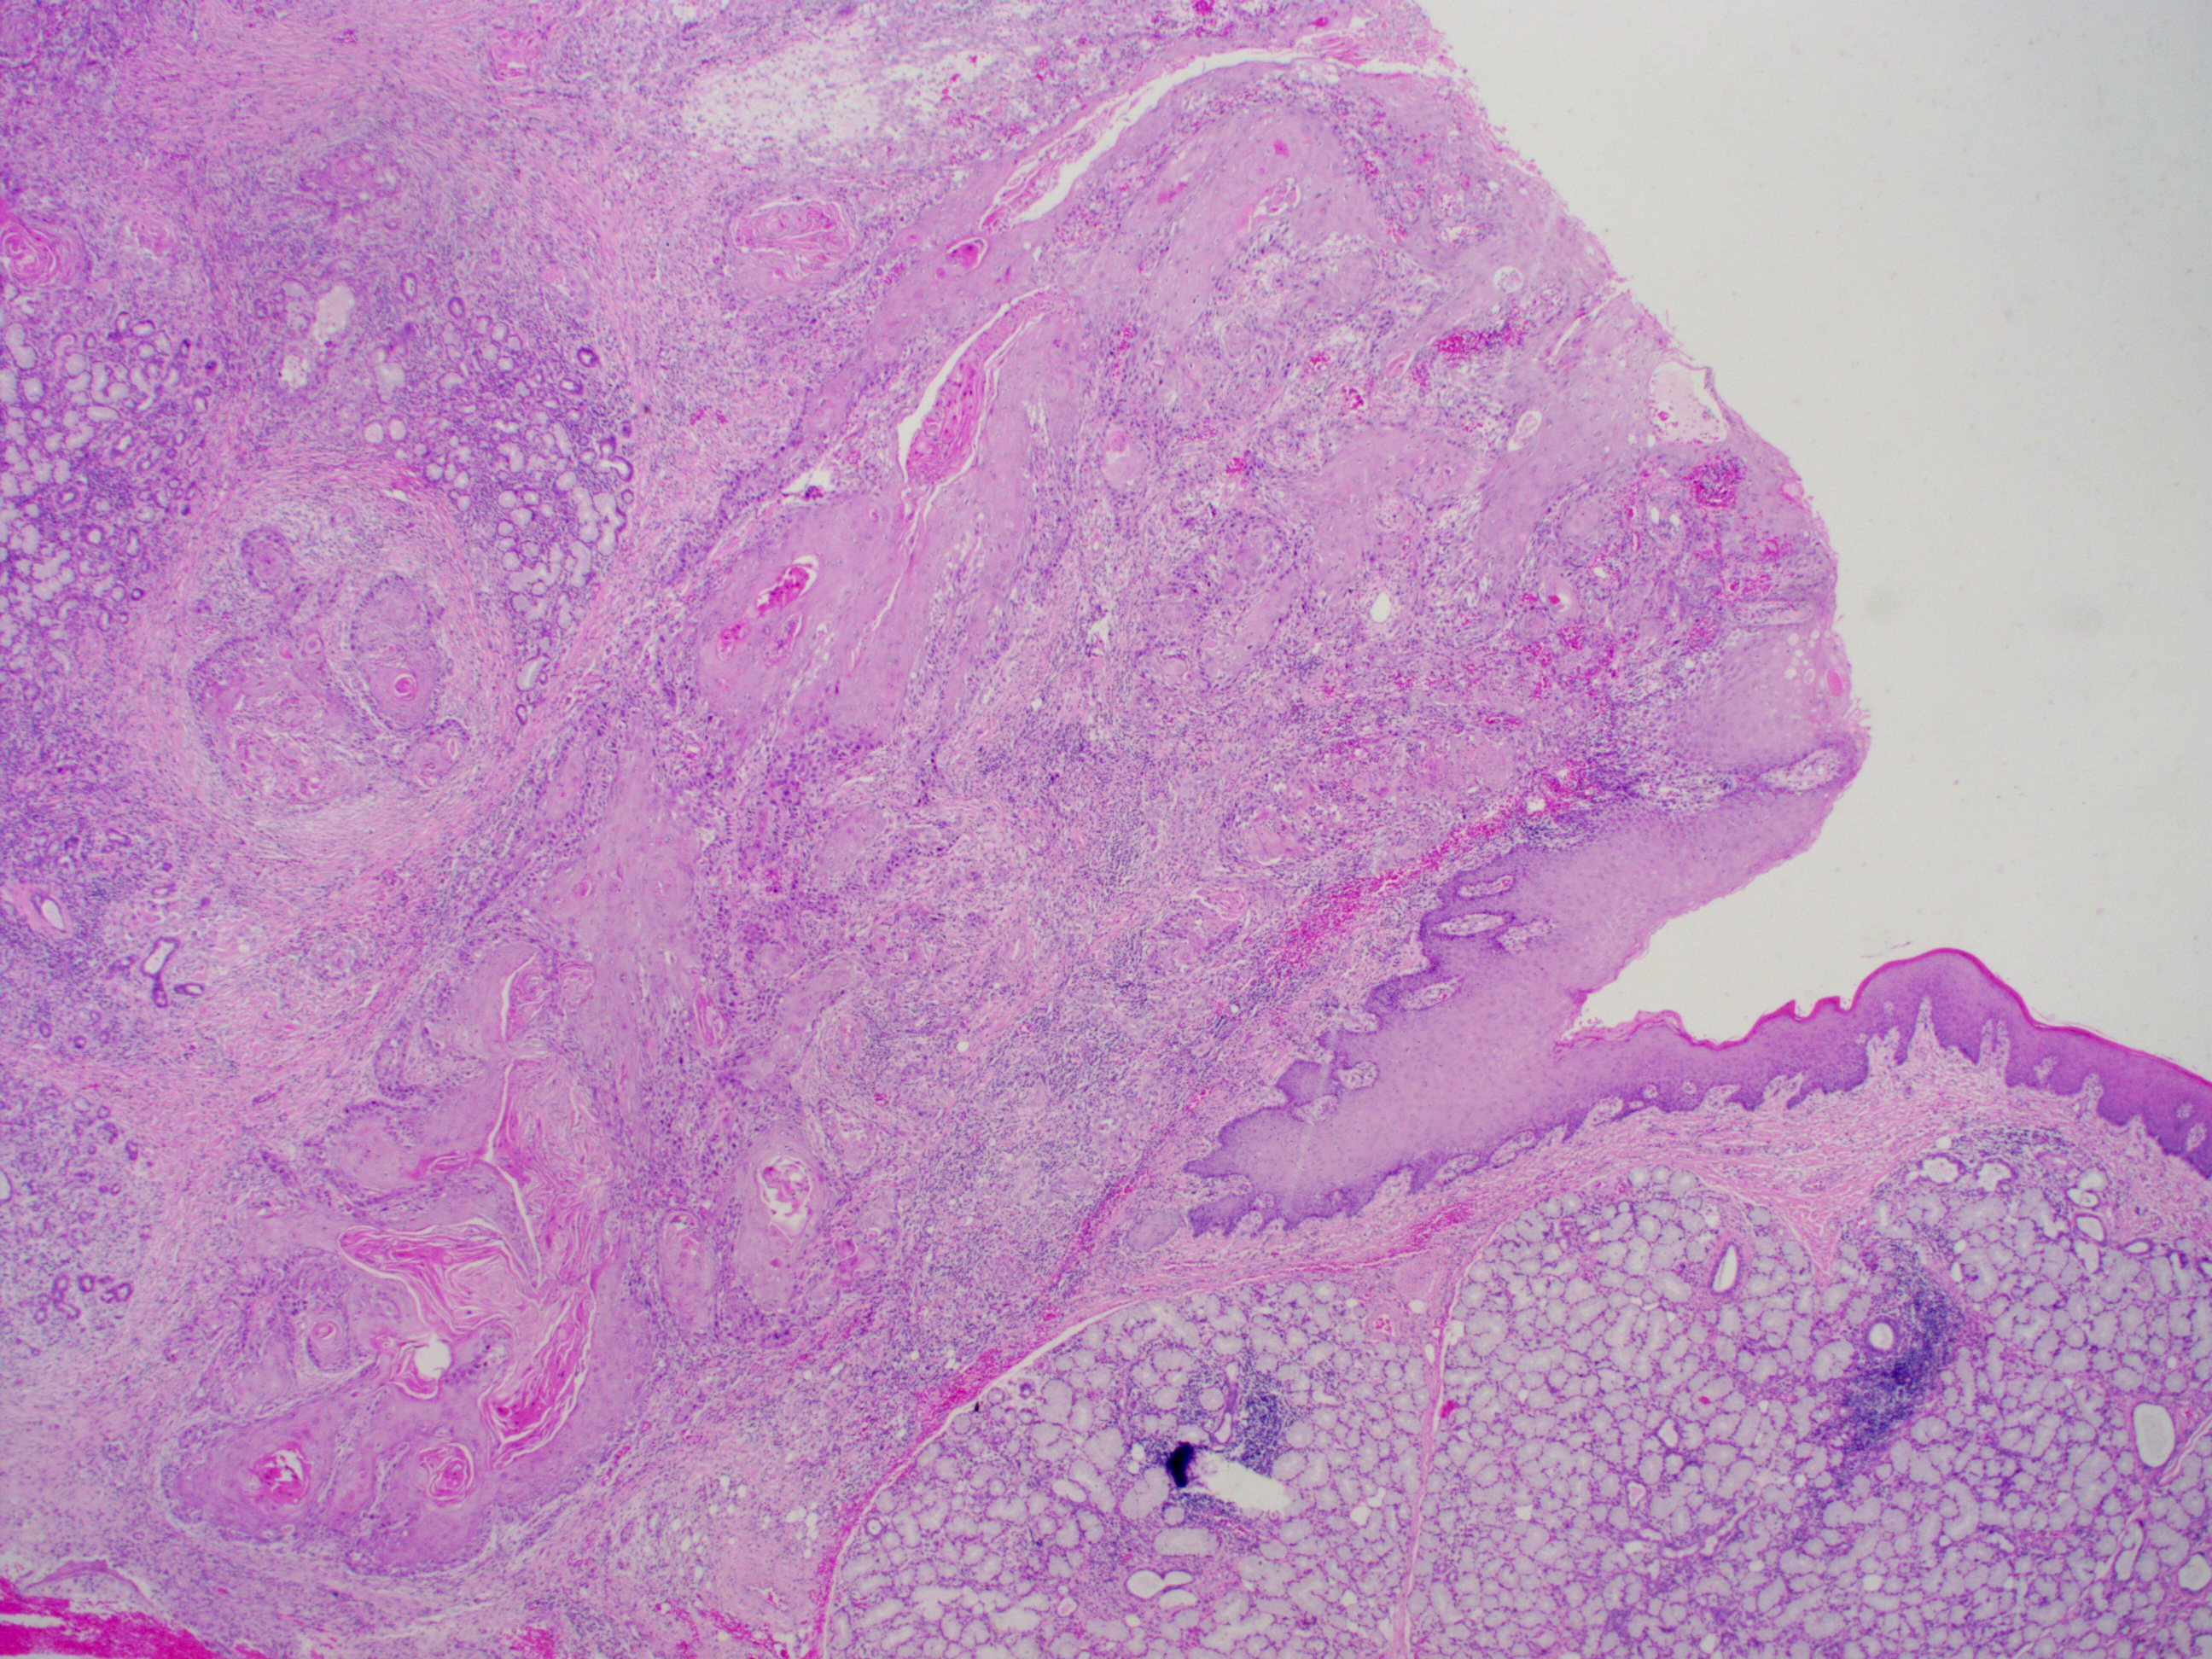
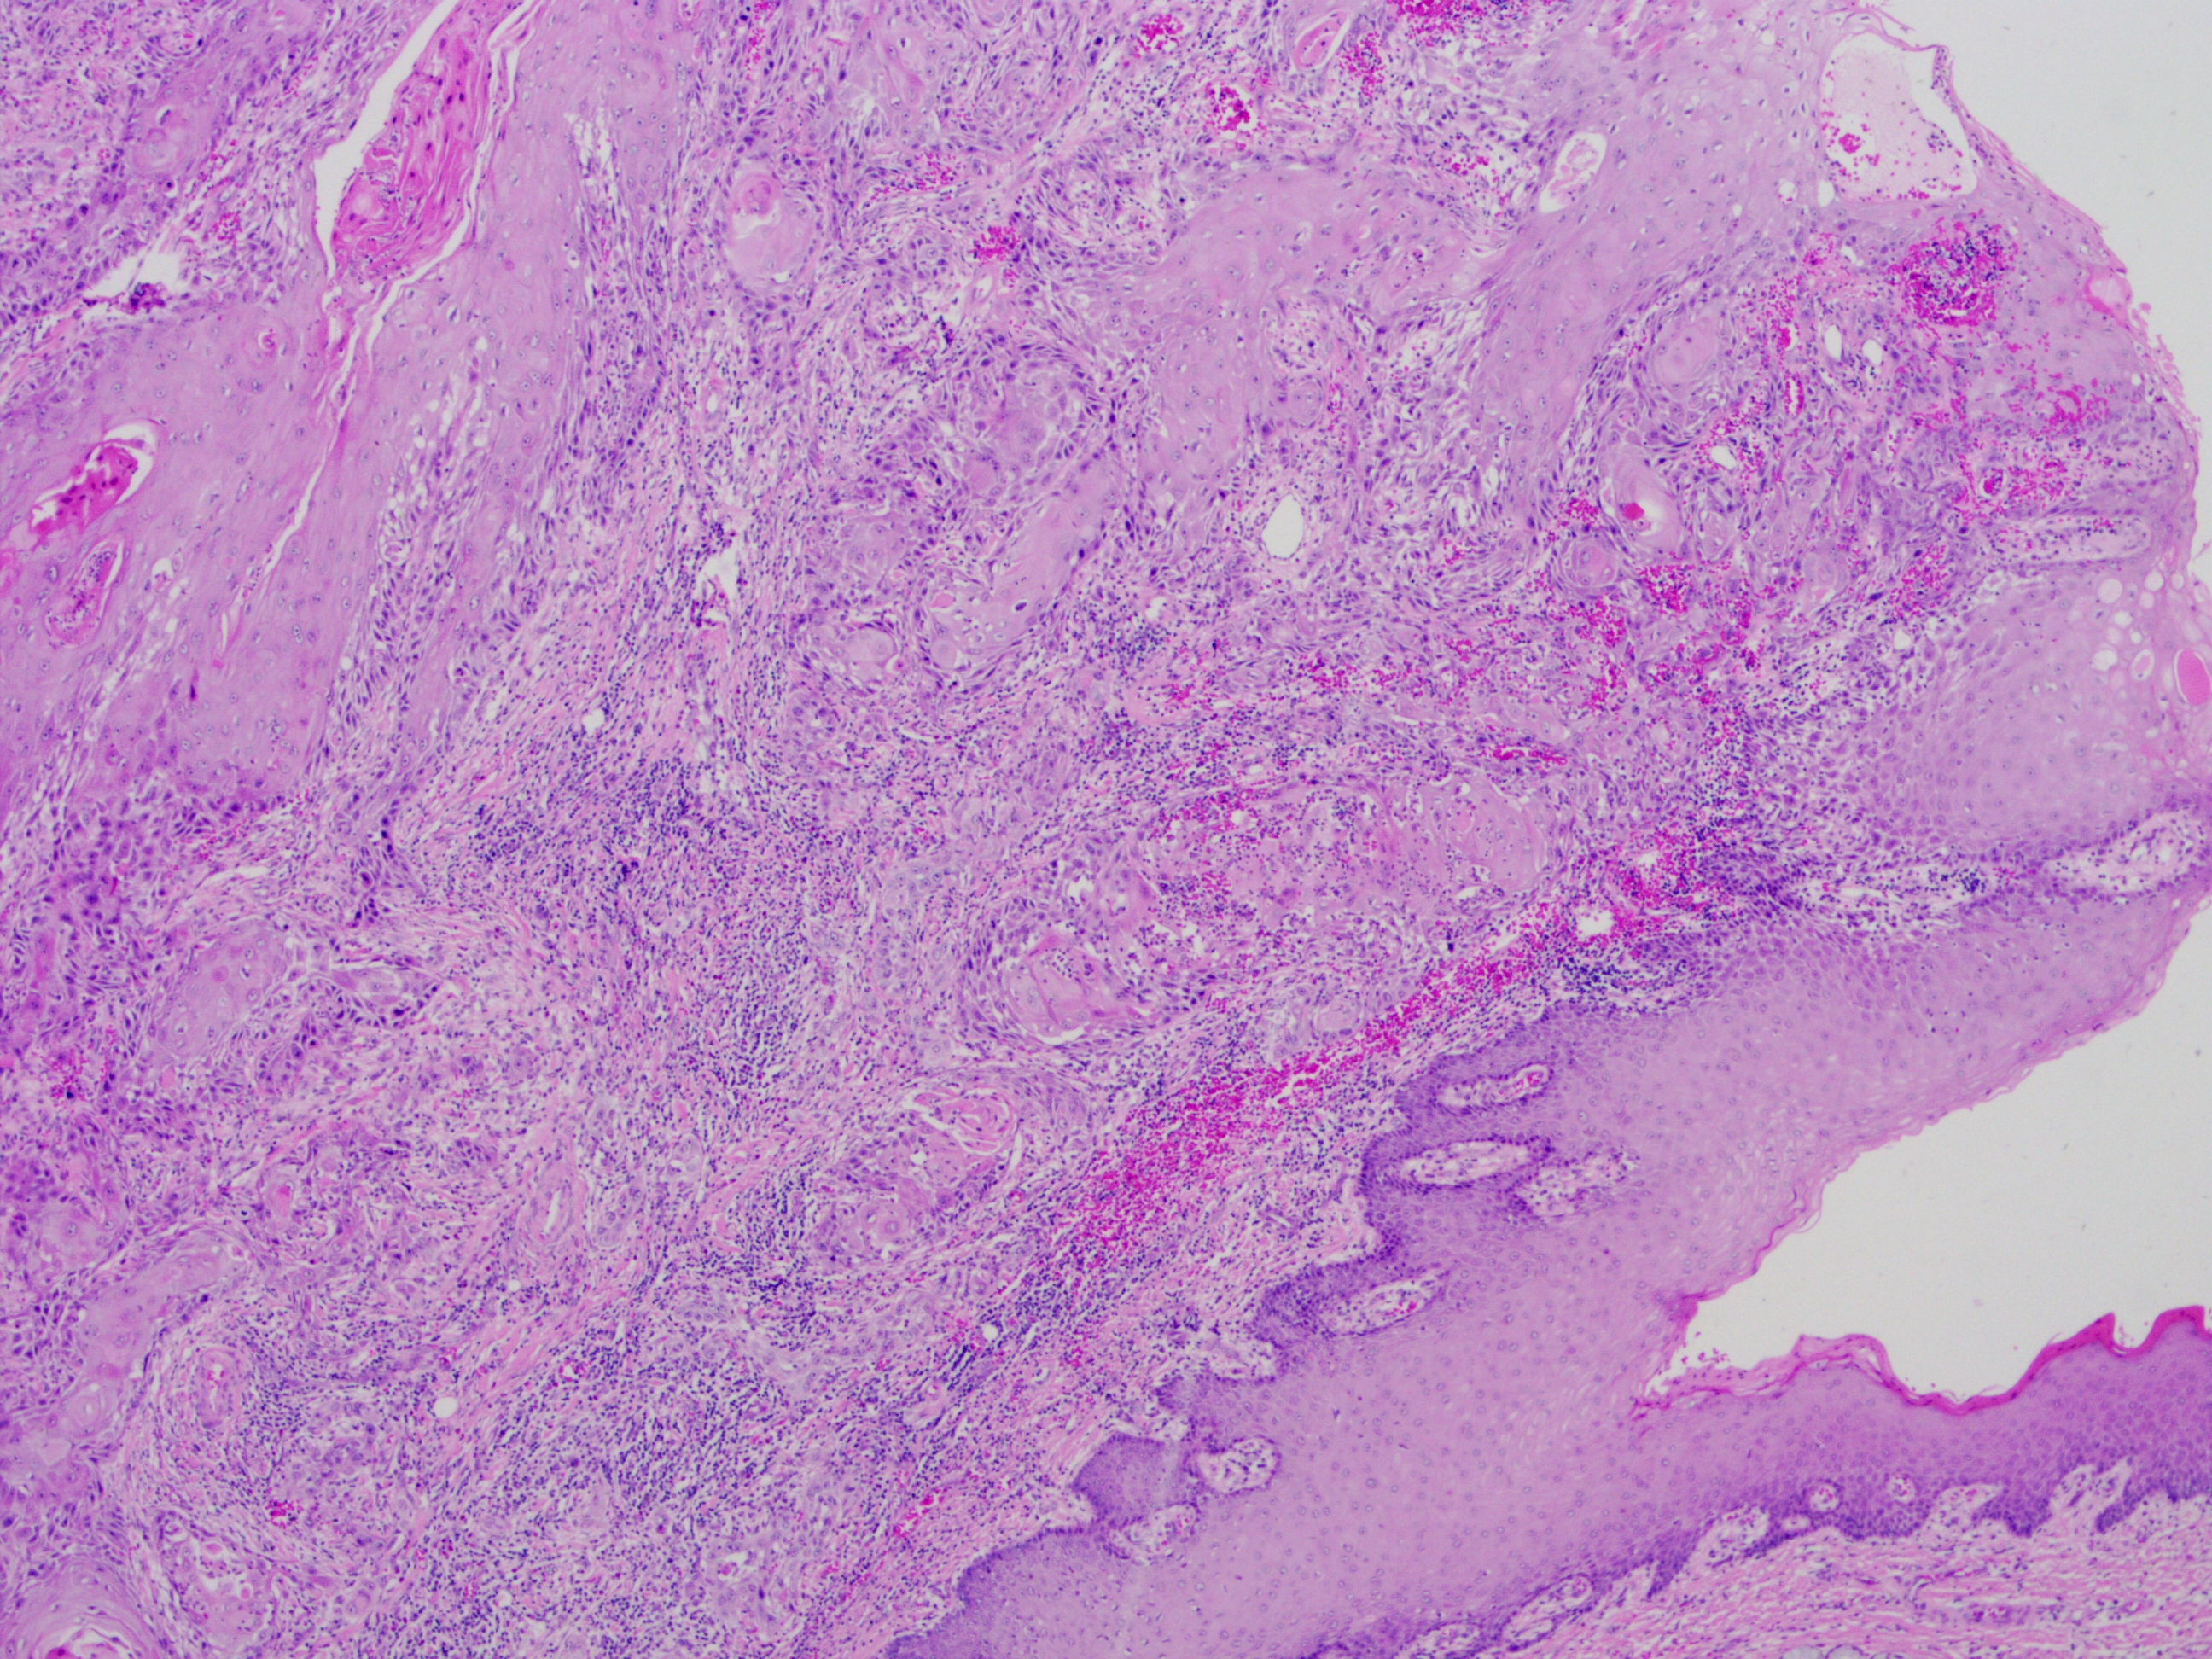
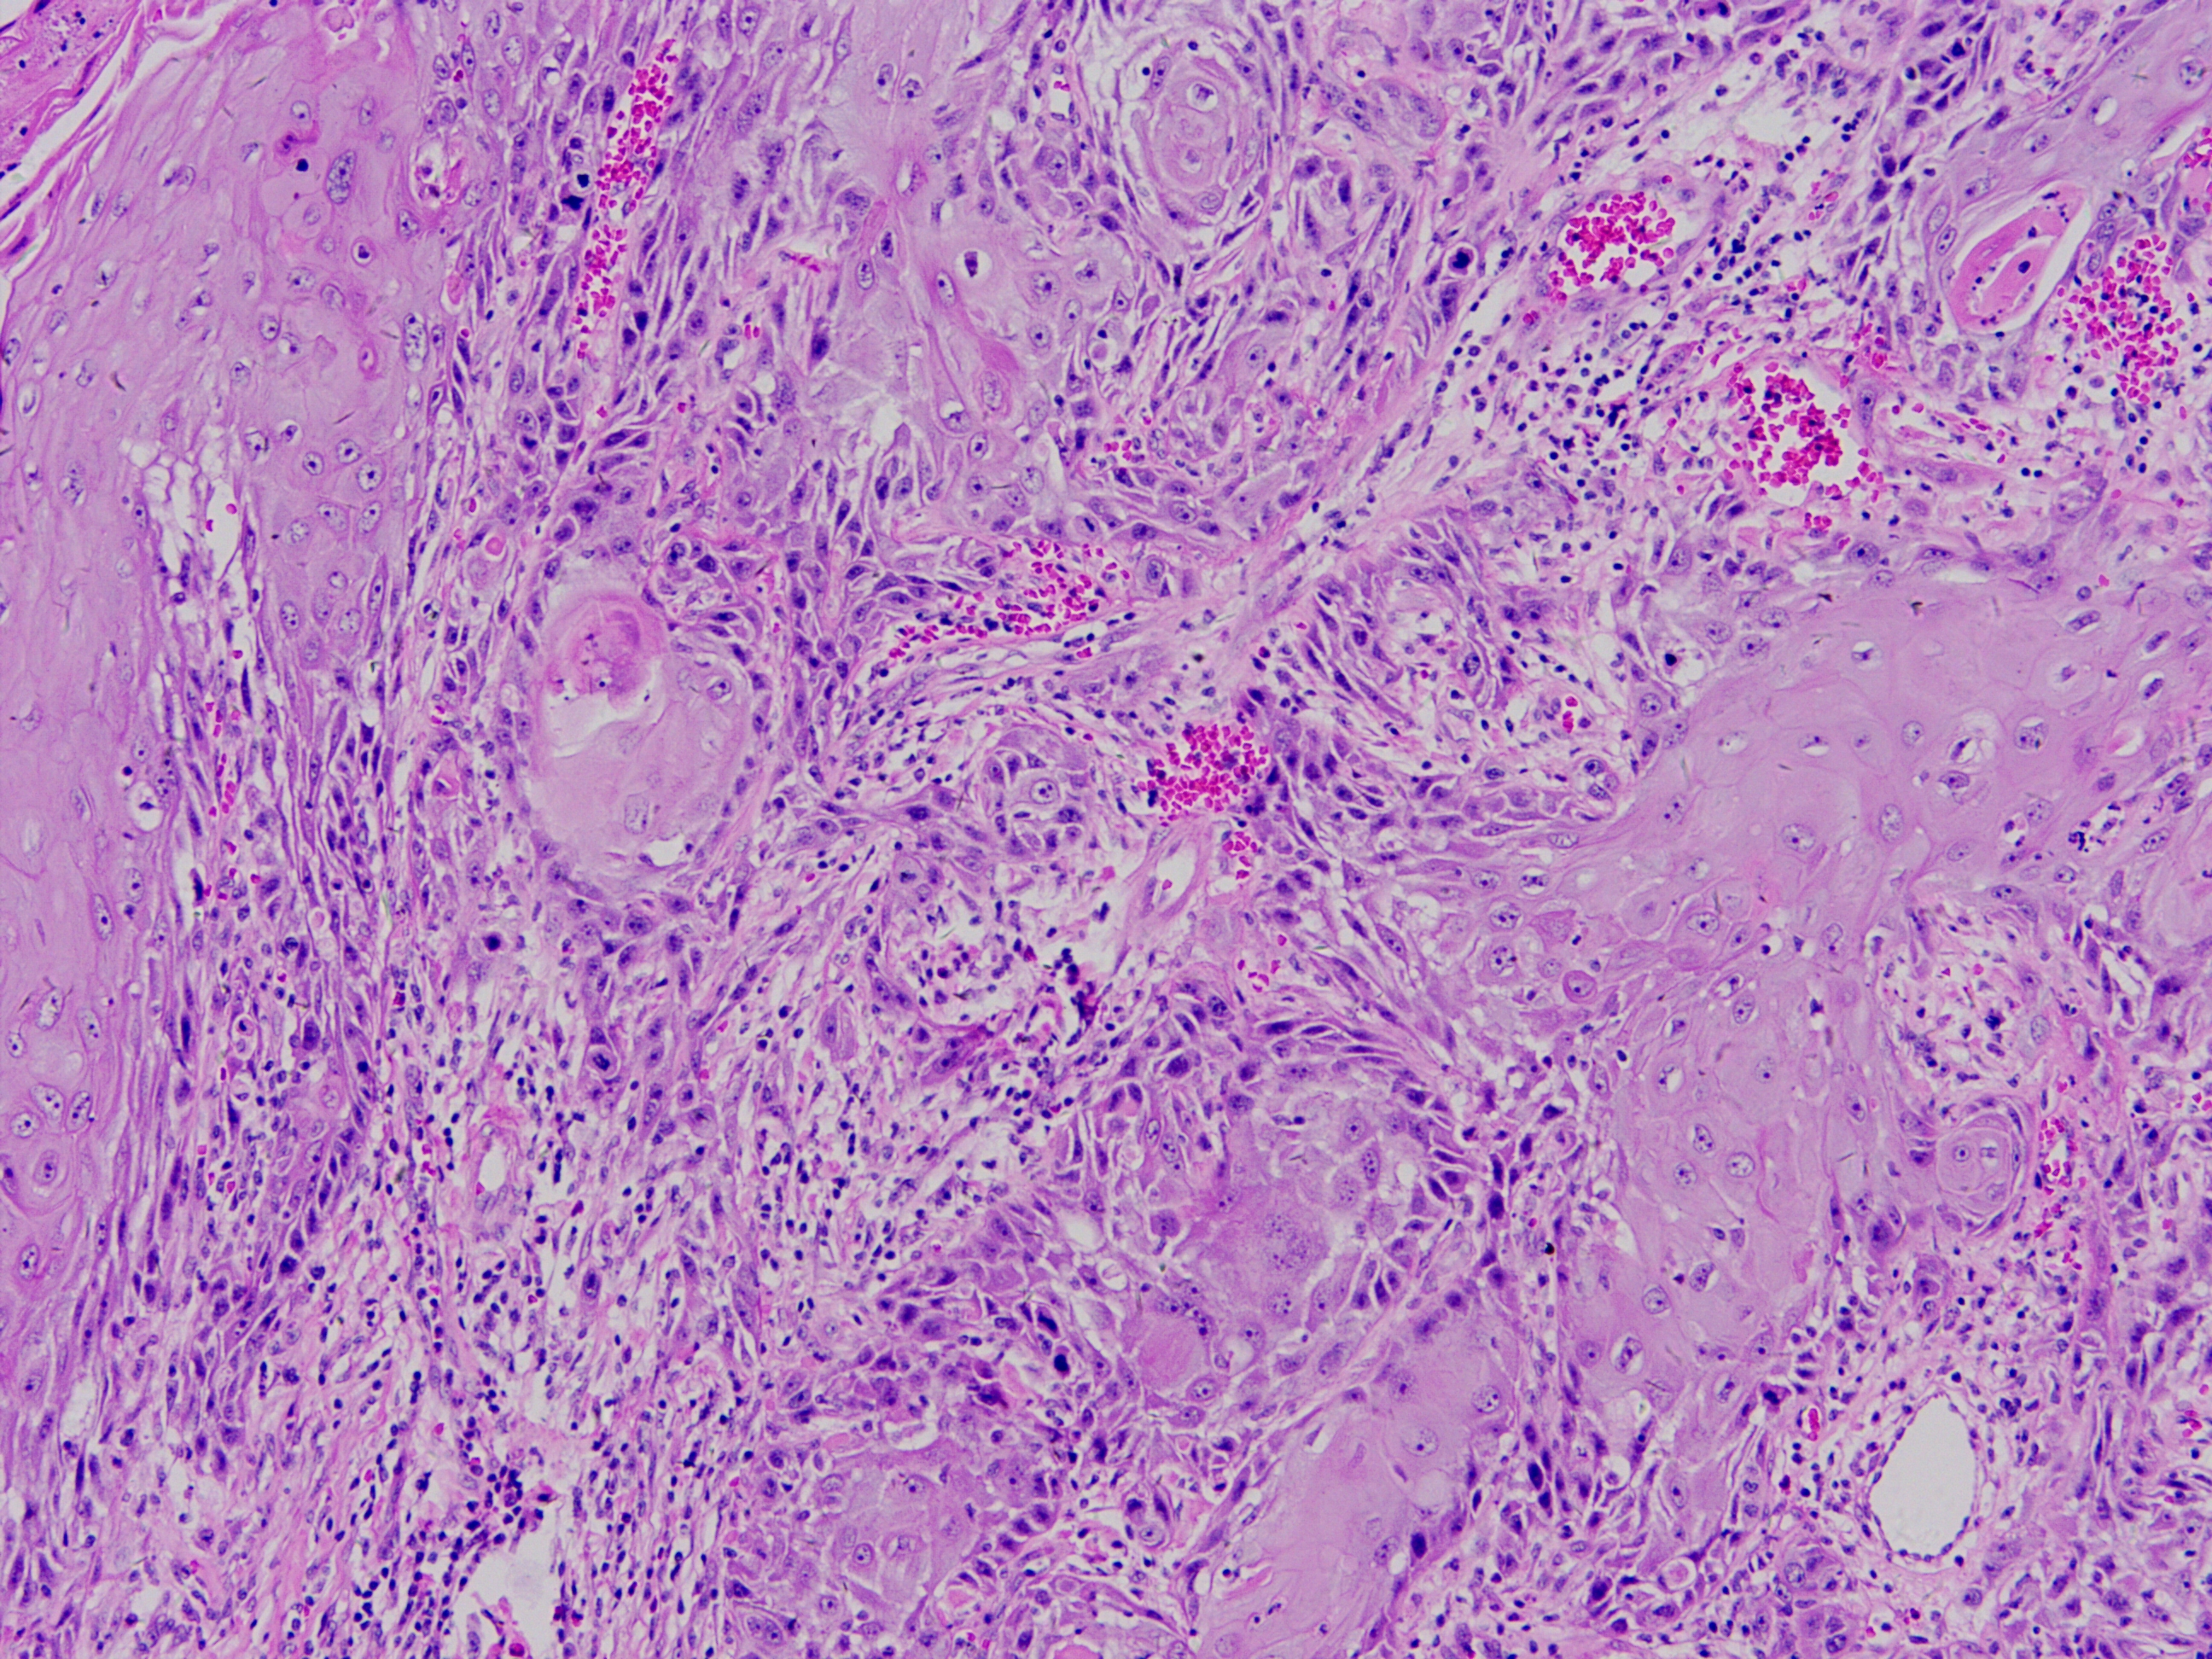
Hematoxylin and eosin section from the gingiva or jaw, with the tumor photographed through the microscope at total magnifications of 20×, 40× and 100×, in that order.
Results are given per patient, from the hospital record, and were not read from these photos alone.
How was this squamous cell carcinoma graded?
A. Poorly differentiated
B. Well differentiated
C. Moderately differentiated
Answer: B. Well differentiated.
The record notes metastasis to head and neck lymph nodes. The record shows no perineural invasion or intravascular tumor emboli. The record gives the surgical margin as clear of tumor.